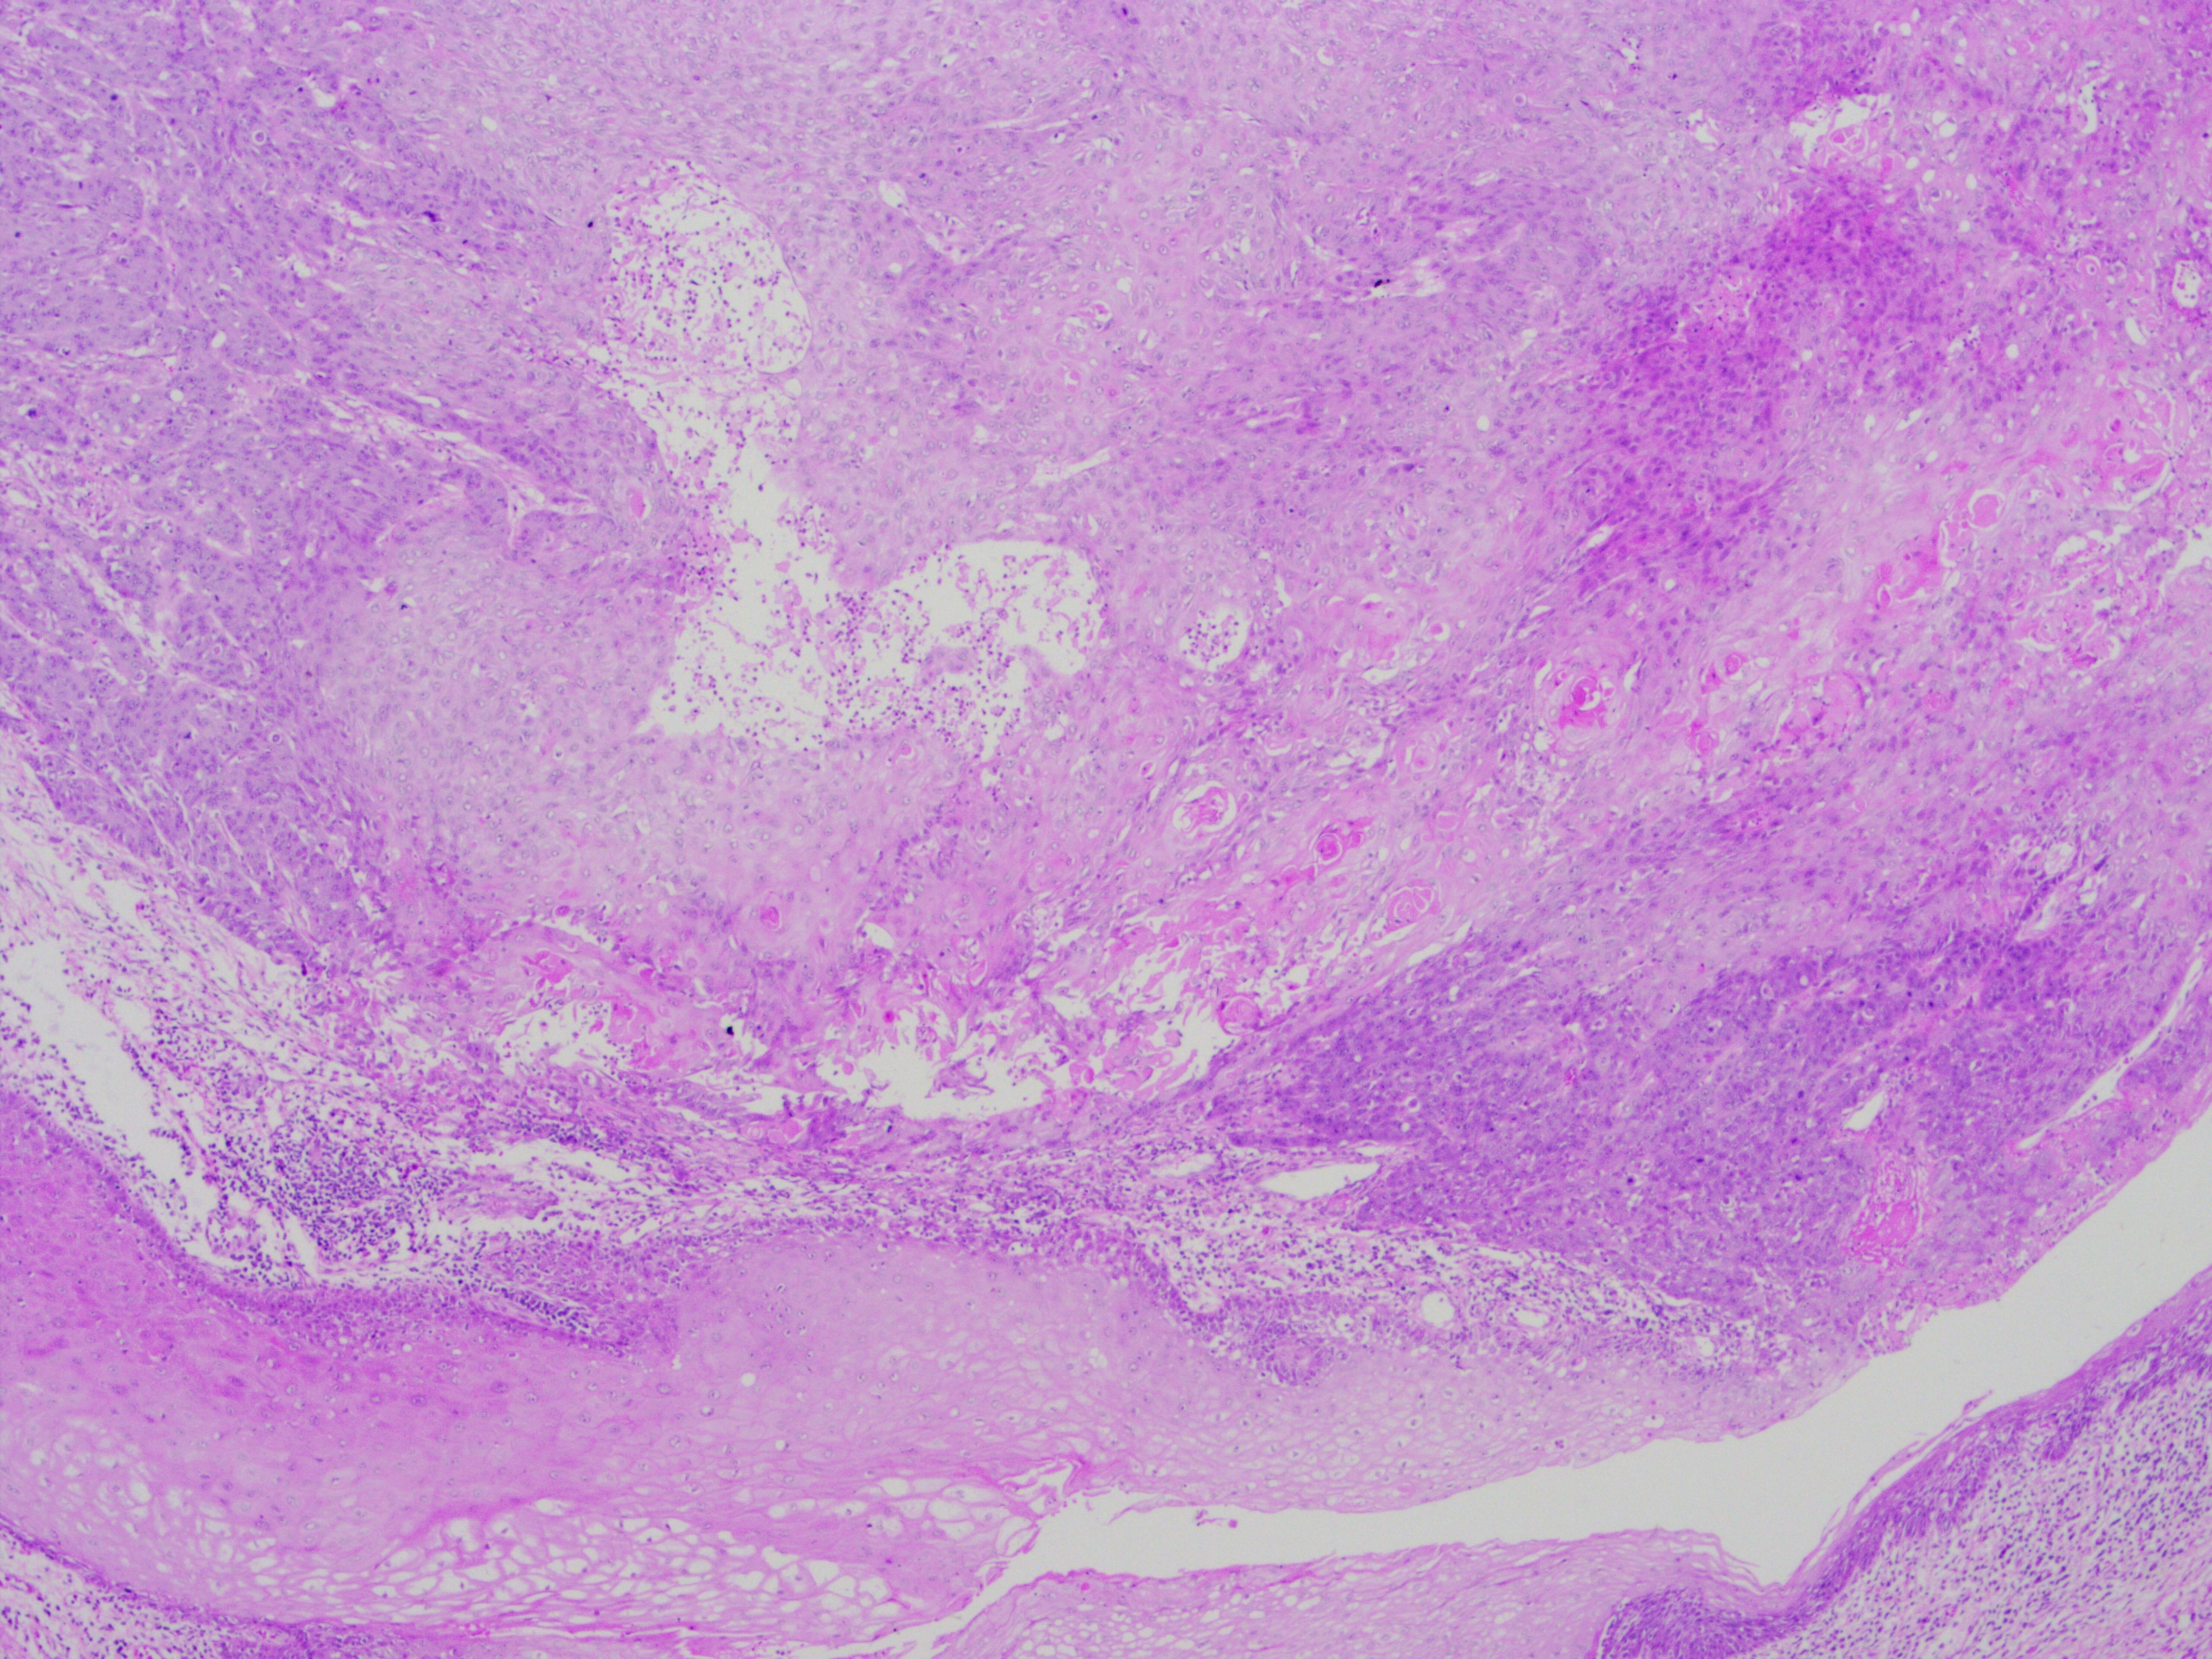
(H&E, ×40)
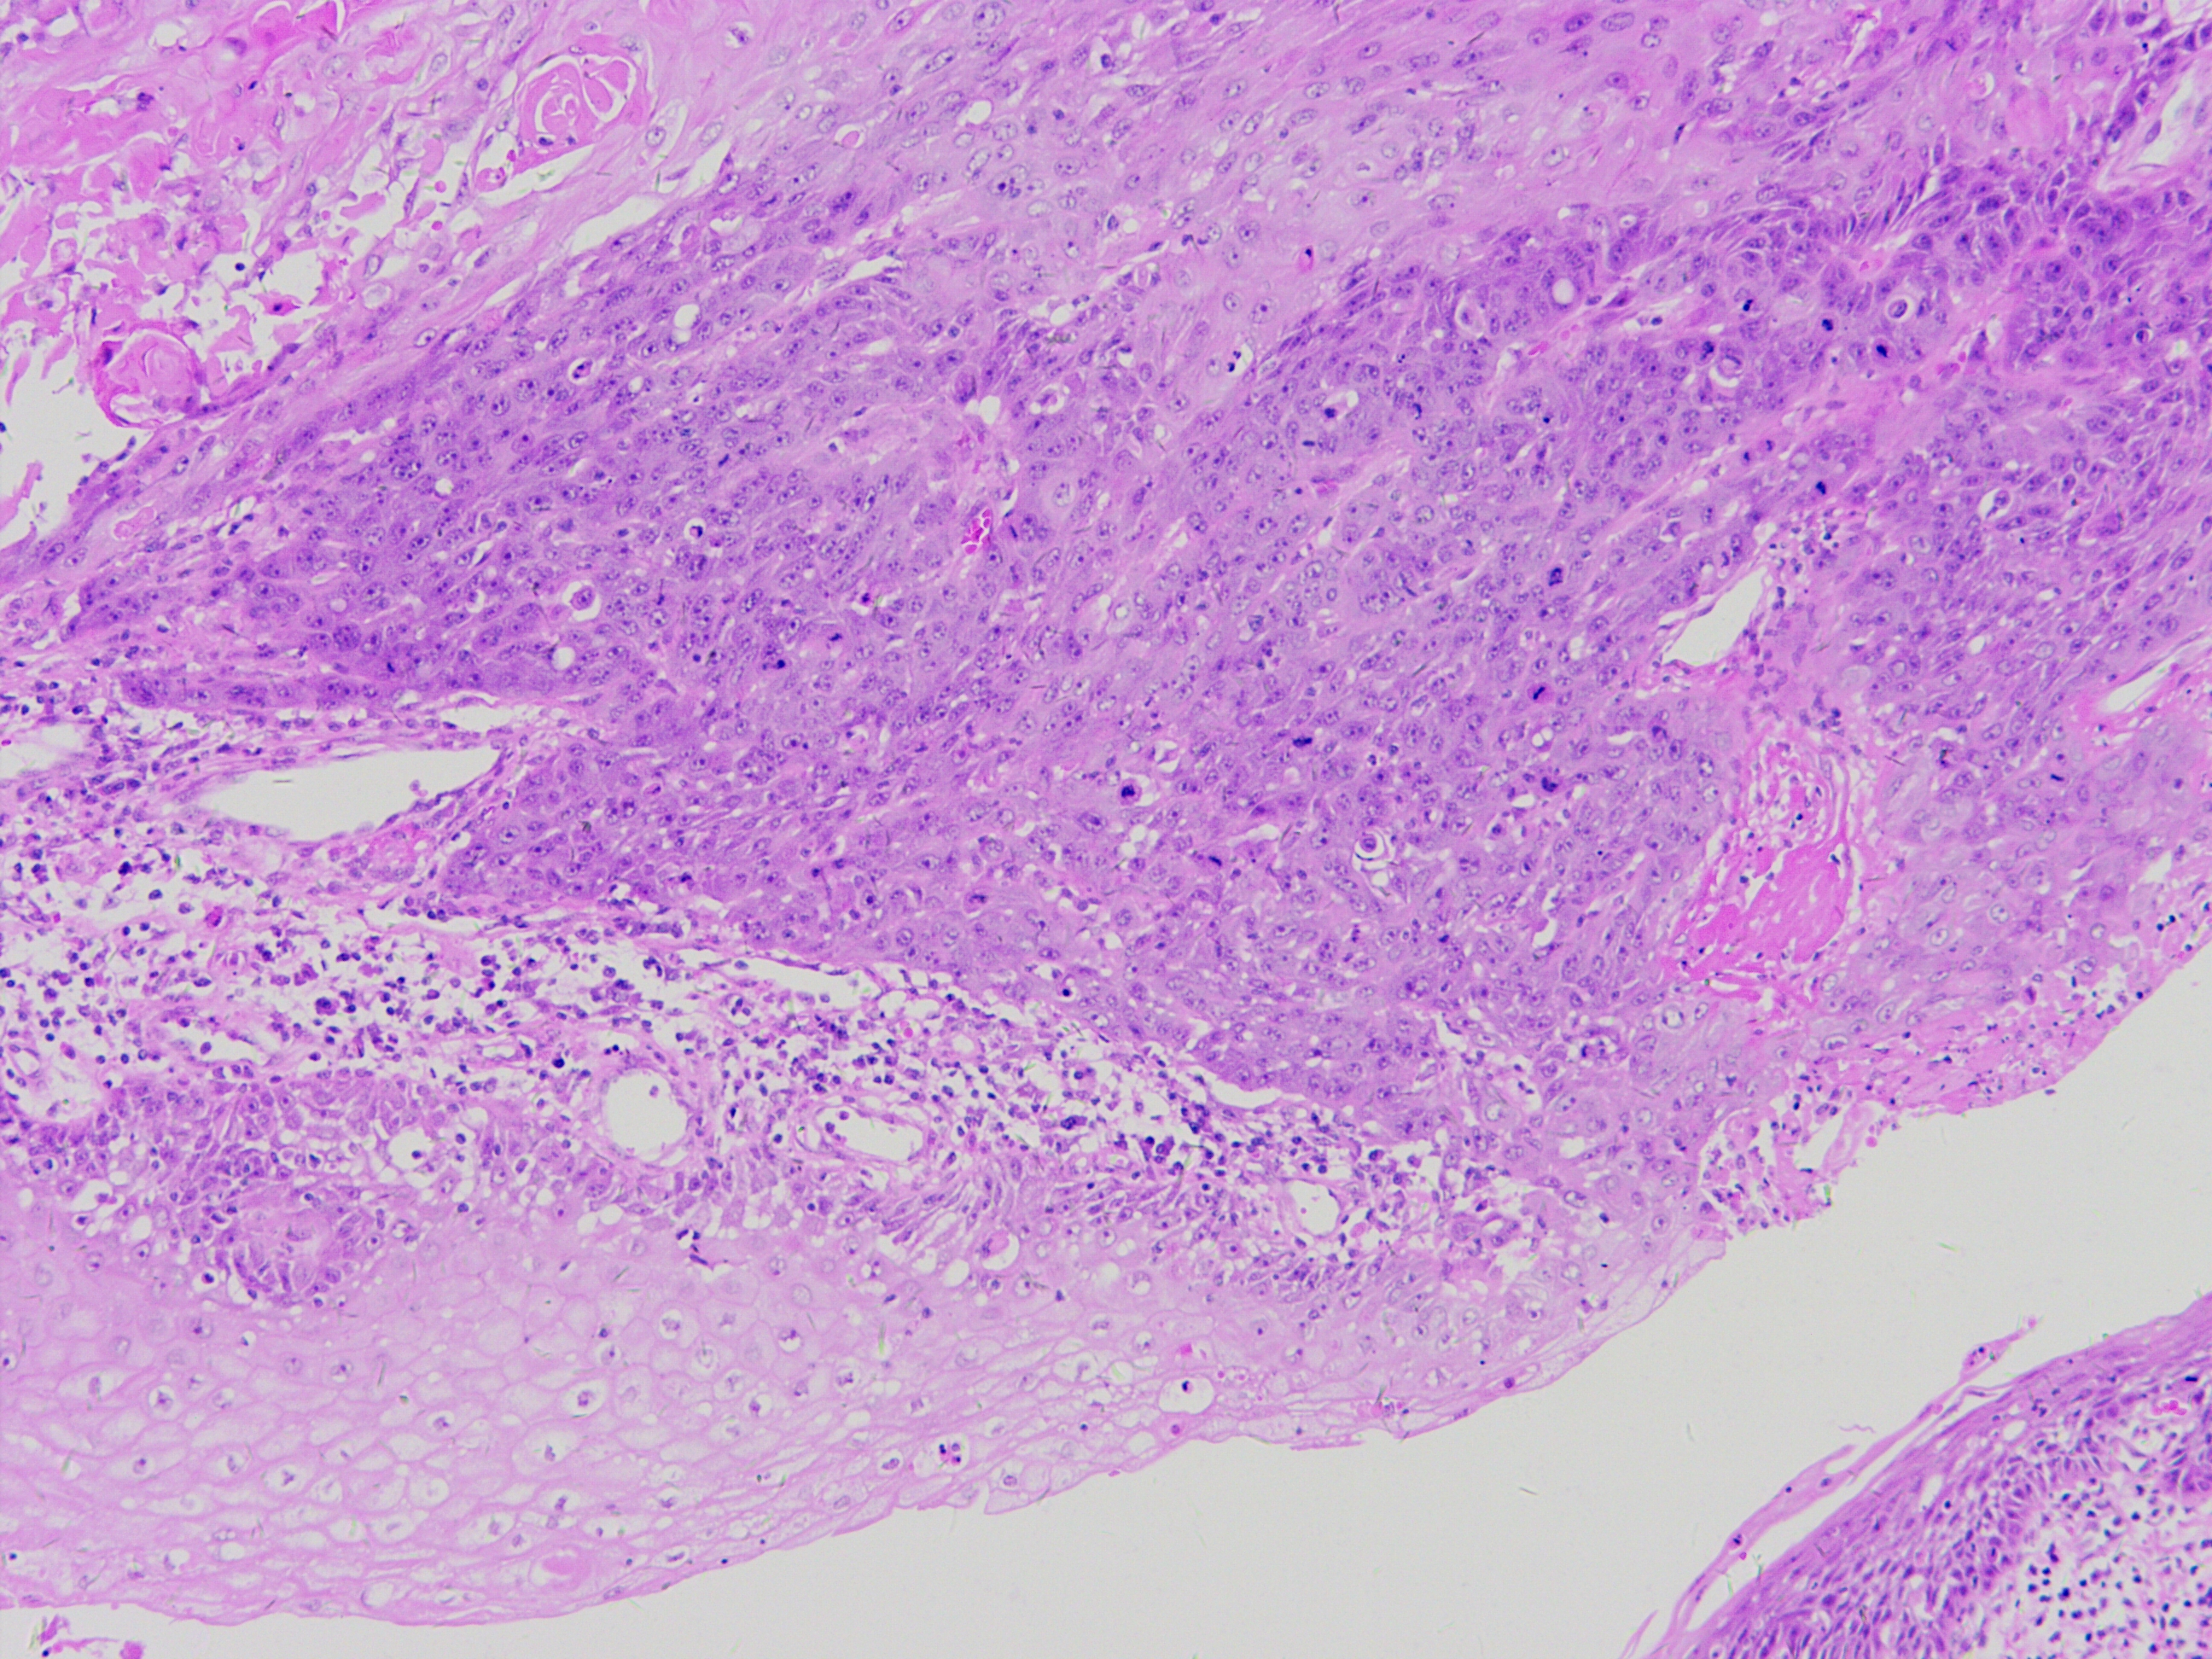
(H&E, ×100)
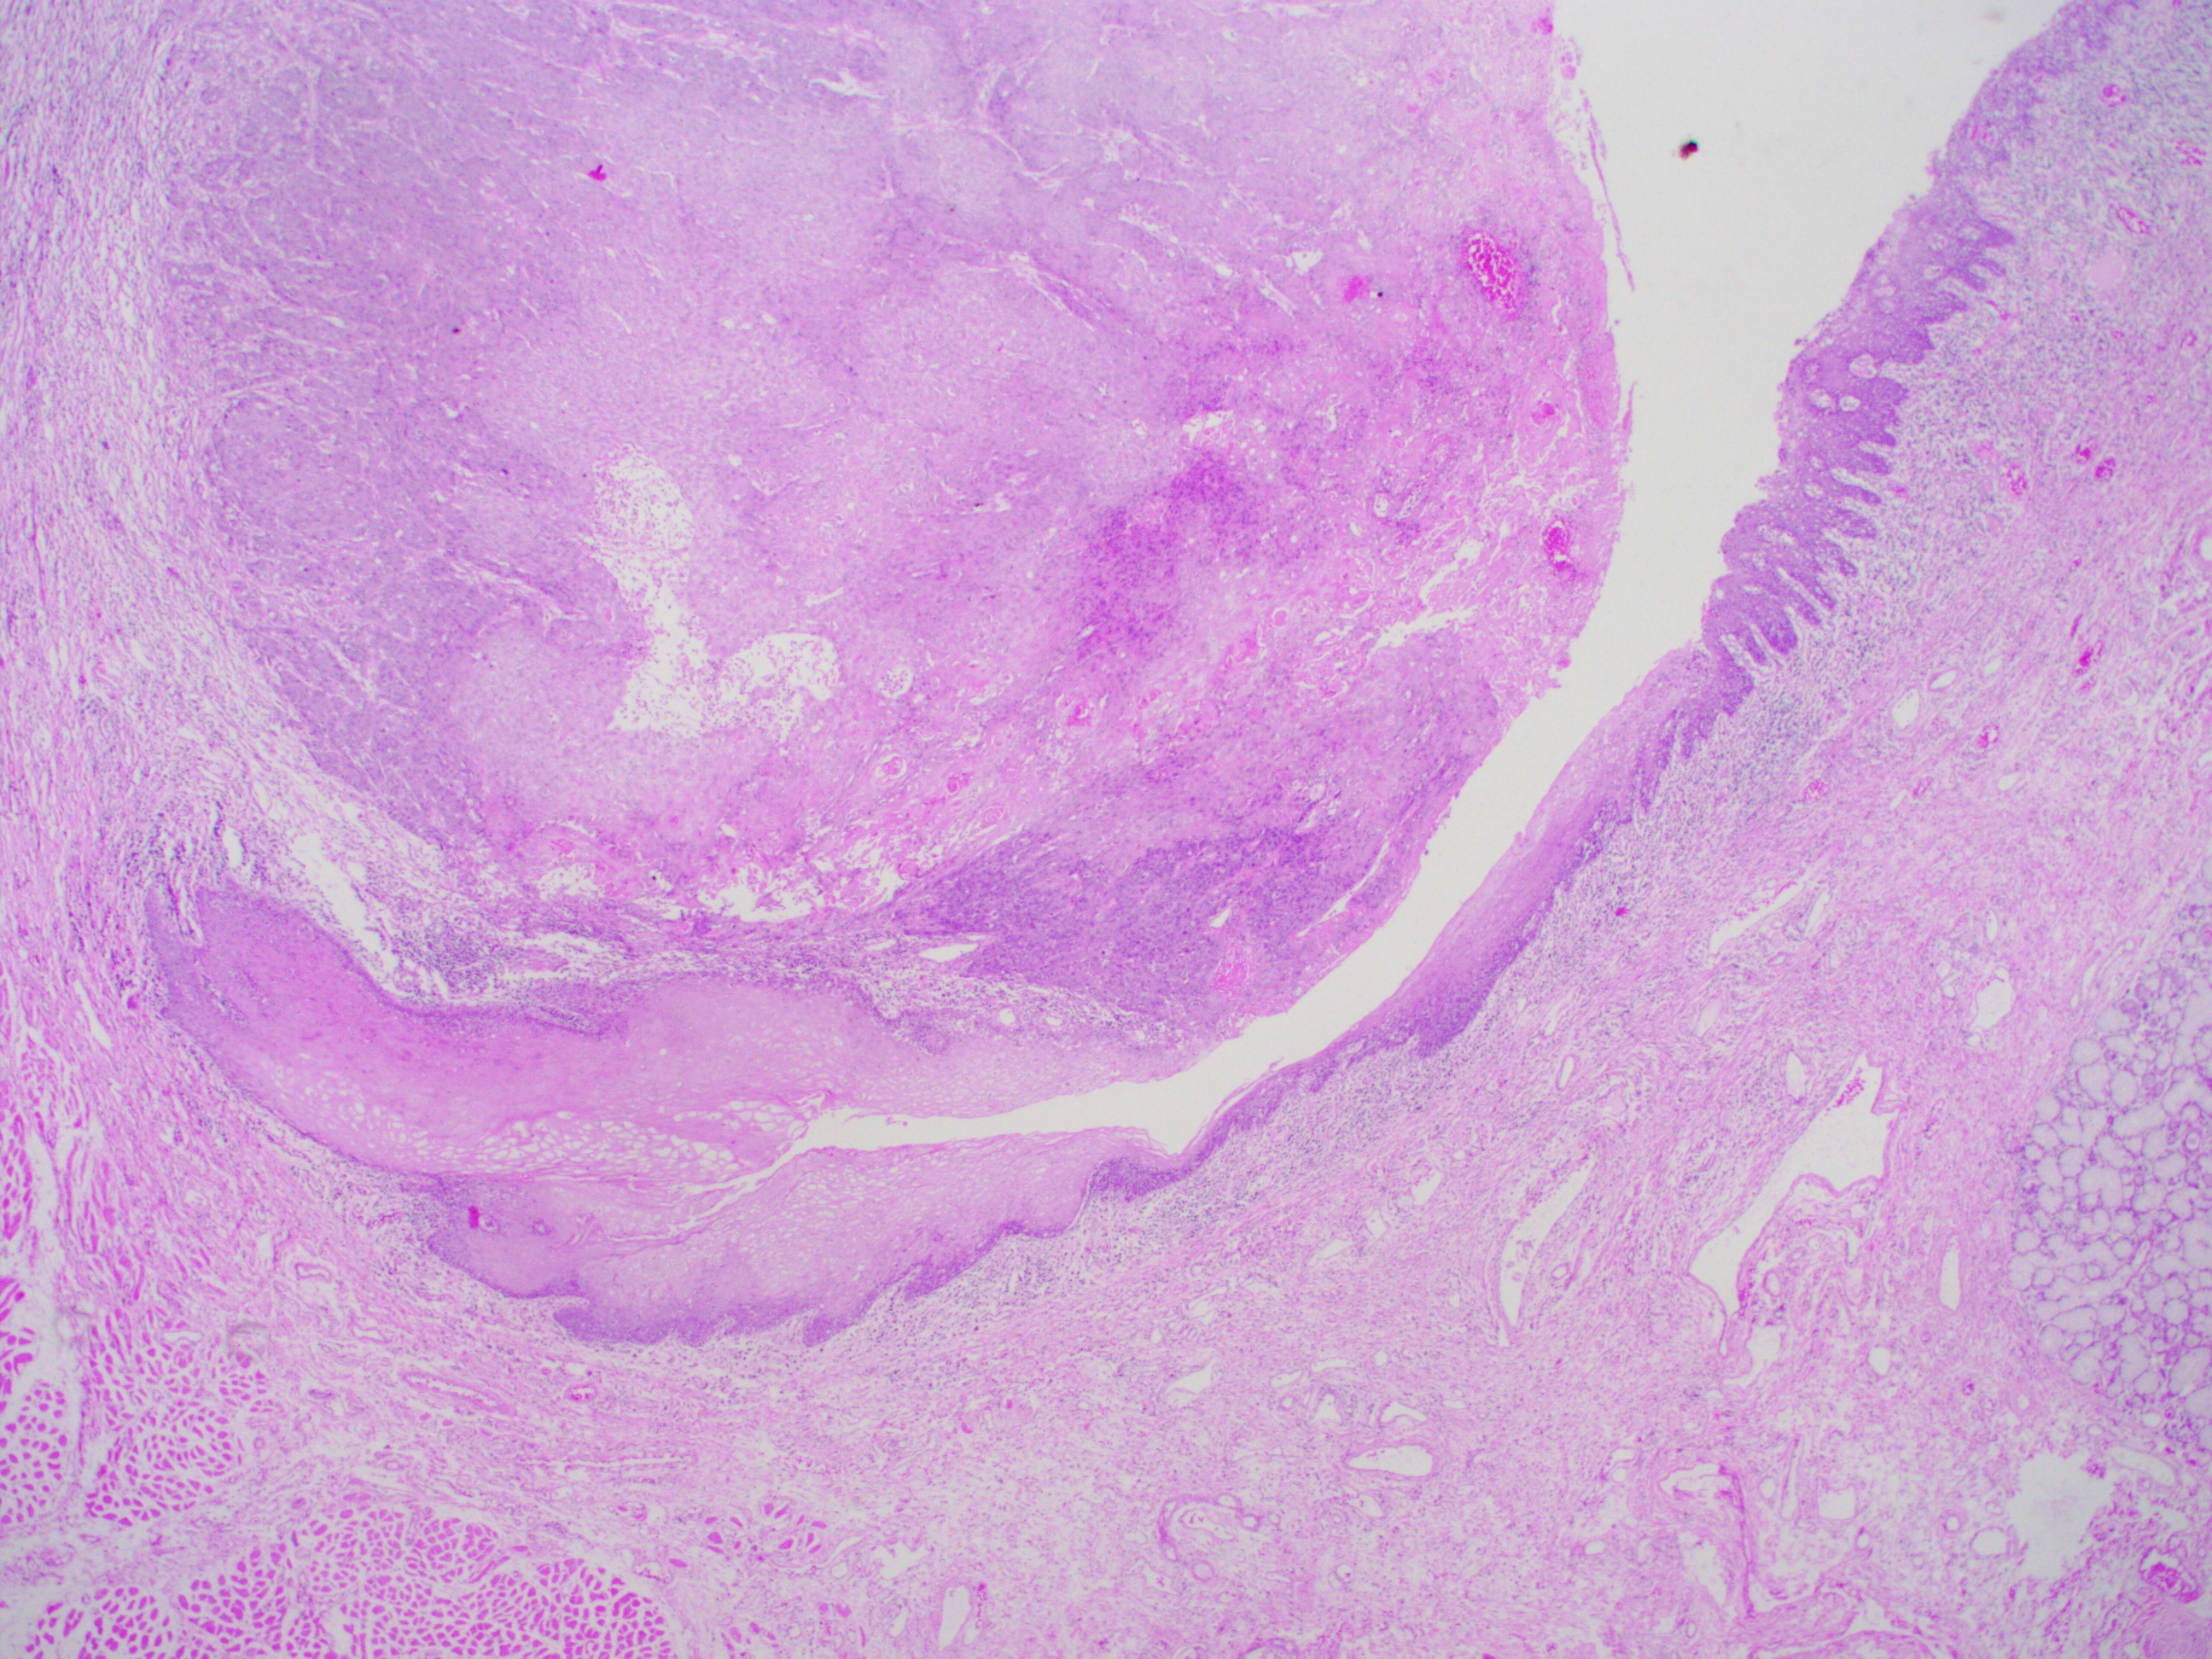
(H&E, ×20)
Light microscopy, hematoxylin and eosin stain, tissue from the tongue. In view is the lesion.
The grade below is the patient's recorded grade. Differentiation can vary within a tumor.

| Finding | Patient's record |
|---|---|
| Diagnosis | oral squamous cell carcinoma |
| Tumor differentiation | moderately differentiated |